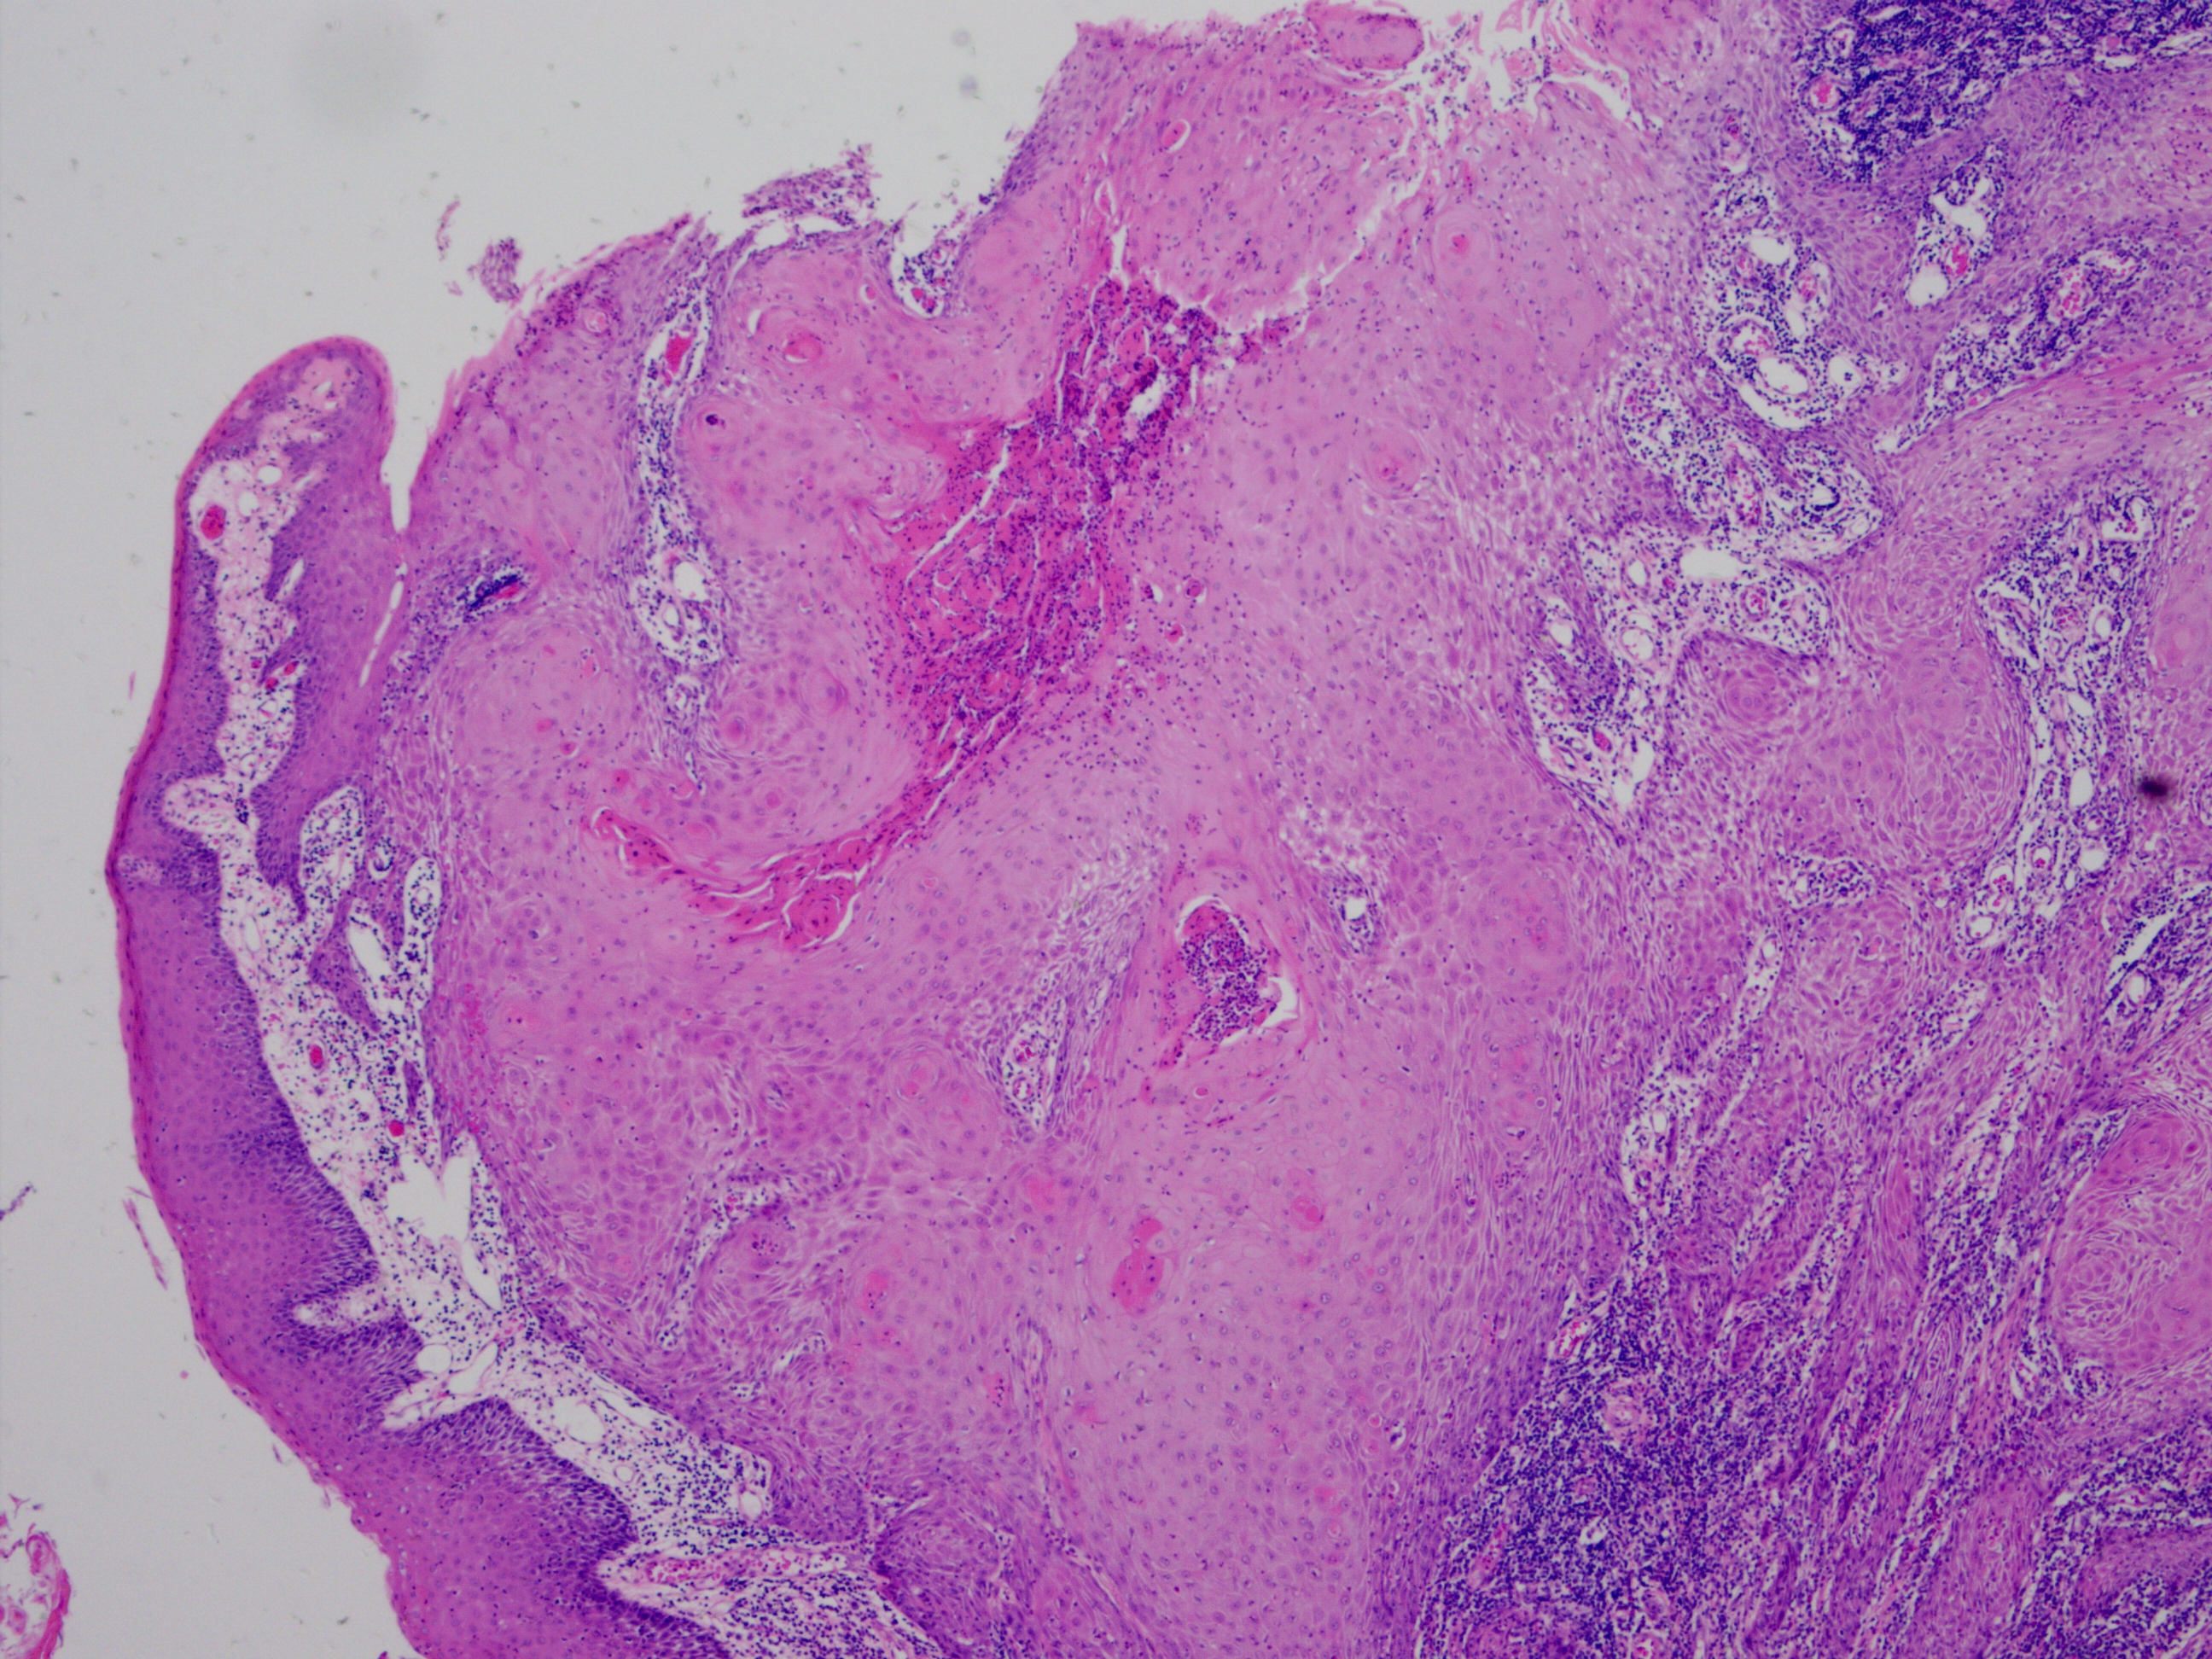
Image 1: H&E stain, ×40.
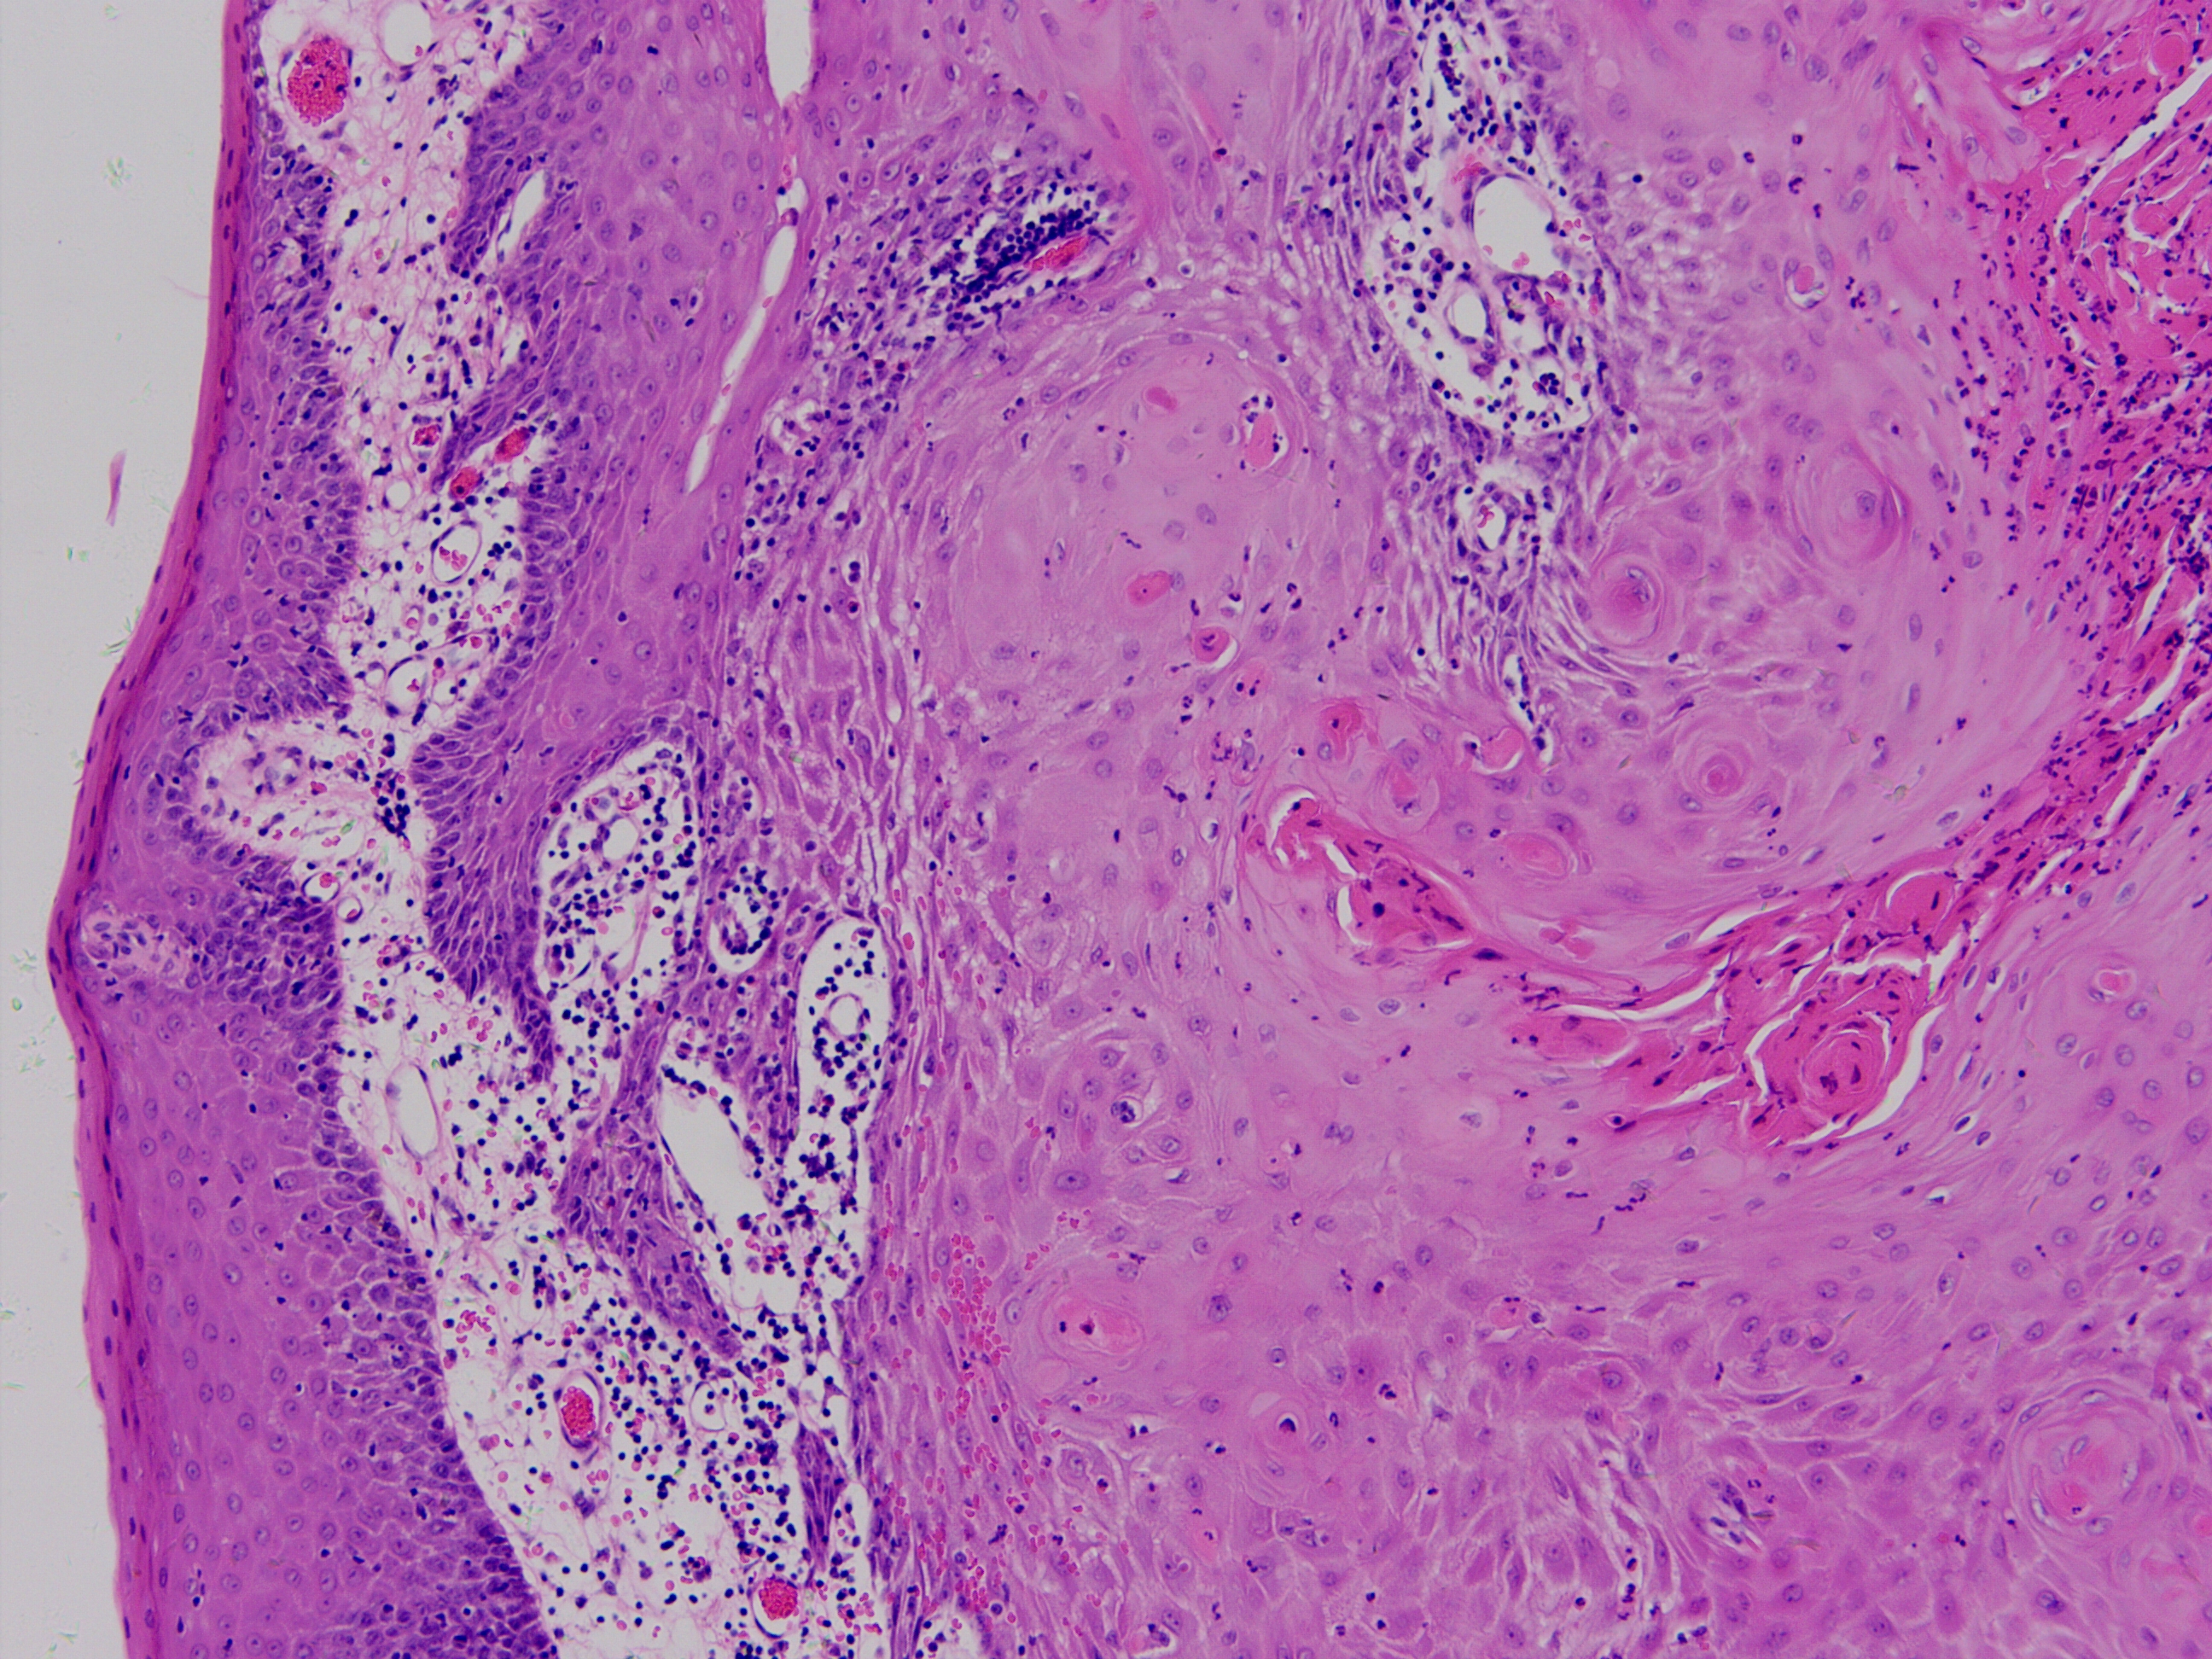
Image 2: H&E stain, ×100.
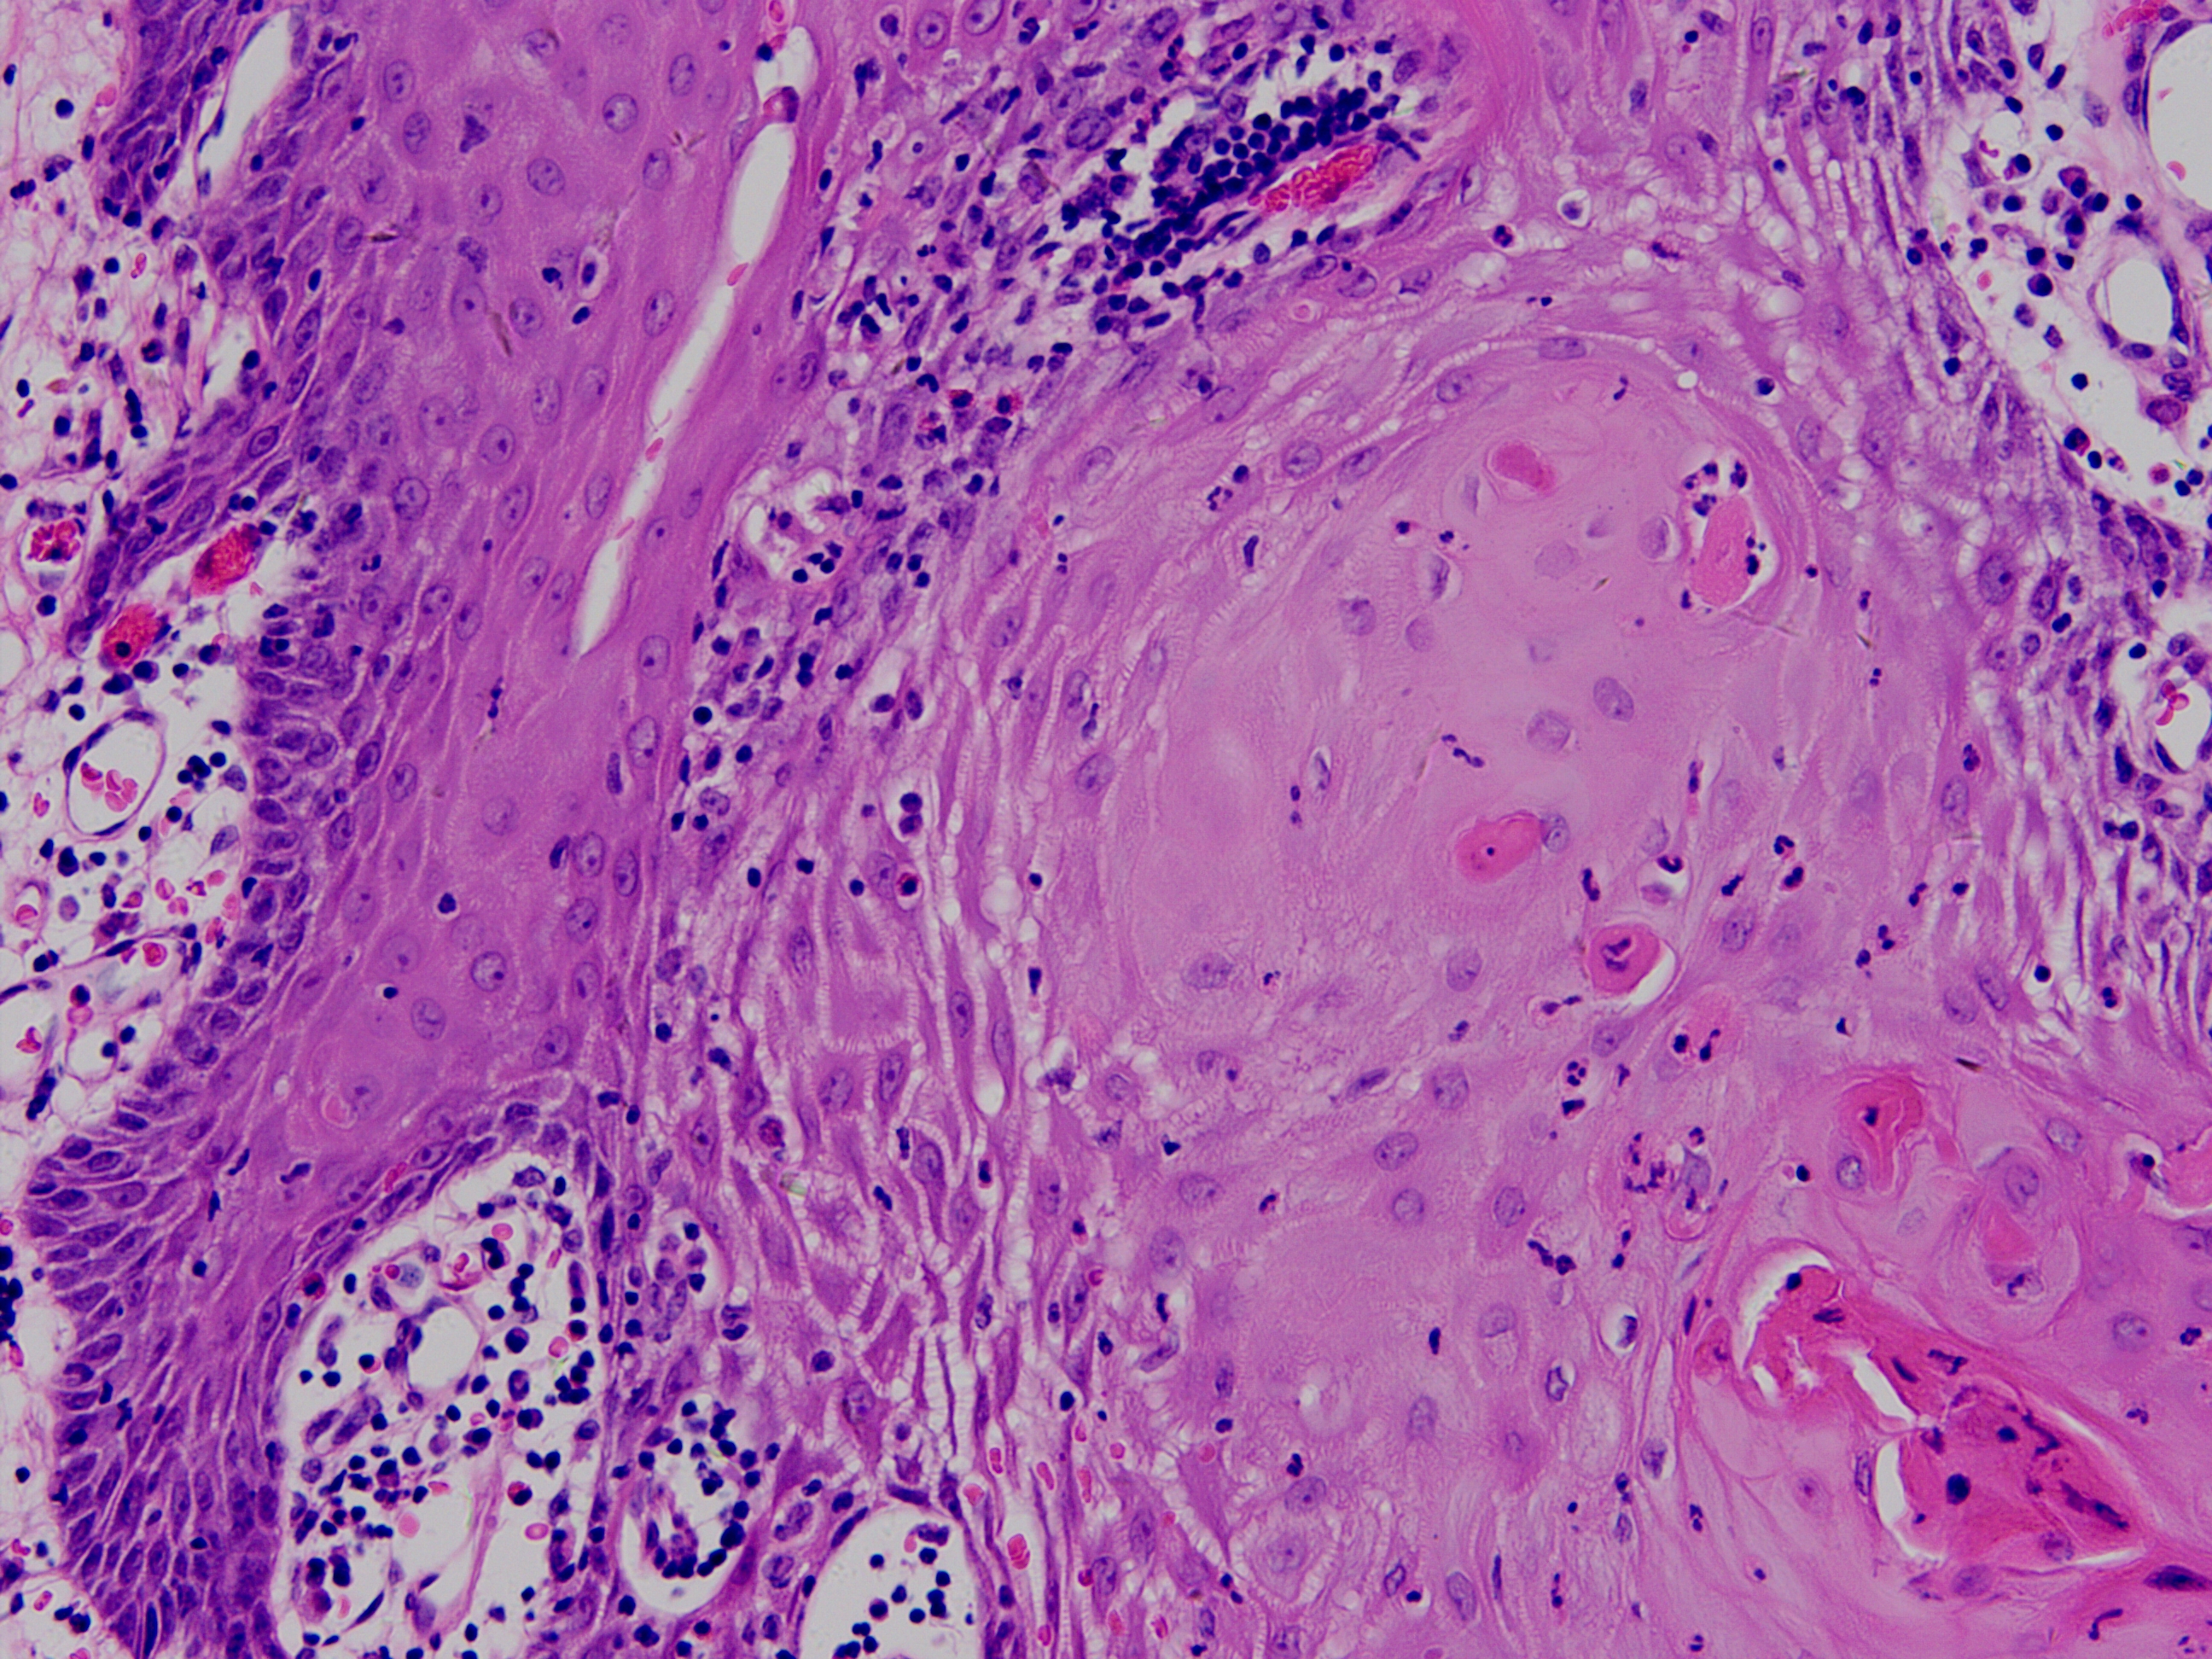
Image 3: H&E stain, ×200.
Three views of one area: a lesion removed from the tongue, stained with H&E, showing the tumor.
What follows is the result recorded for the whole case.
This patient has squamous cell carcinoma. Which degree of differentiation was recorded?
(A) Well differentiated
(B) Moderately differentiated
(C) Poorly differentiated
Well differentiated (option A).